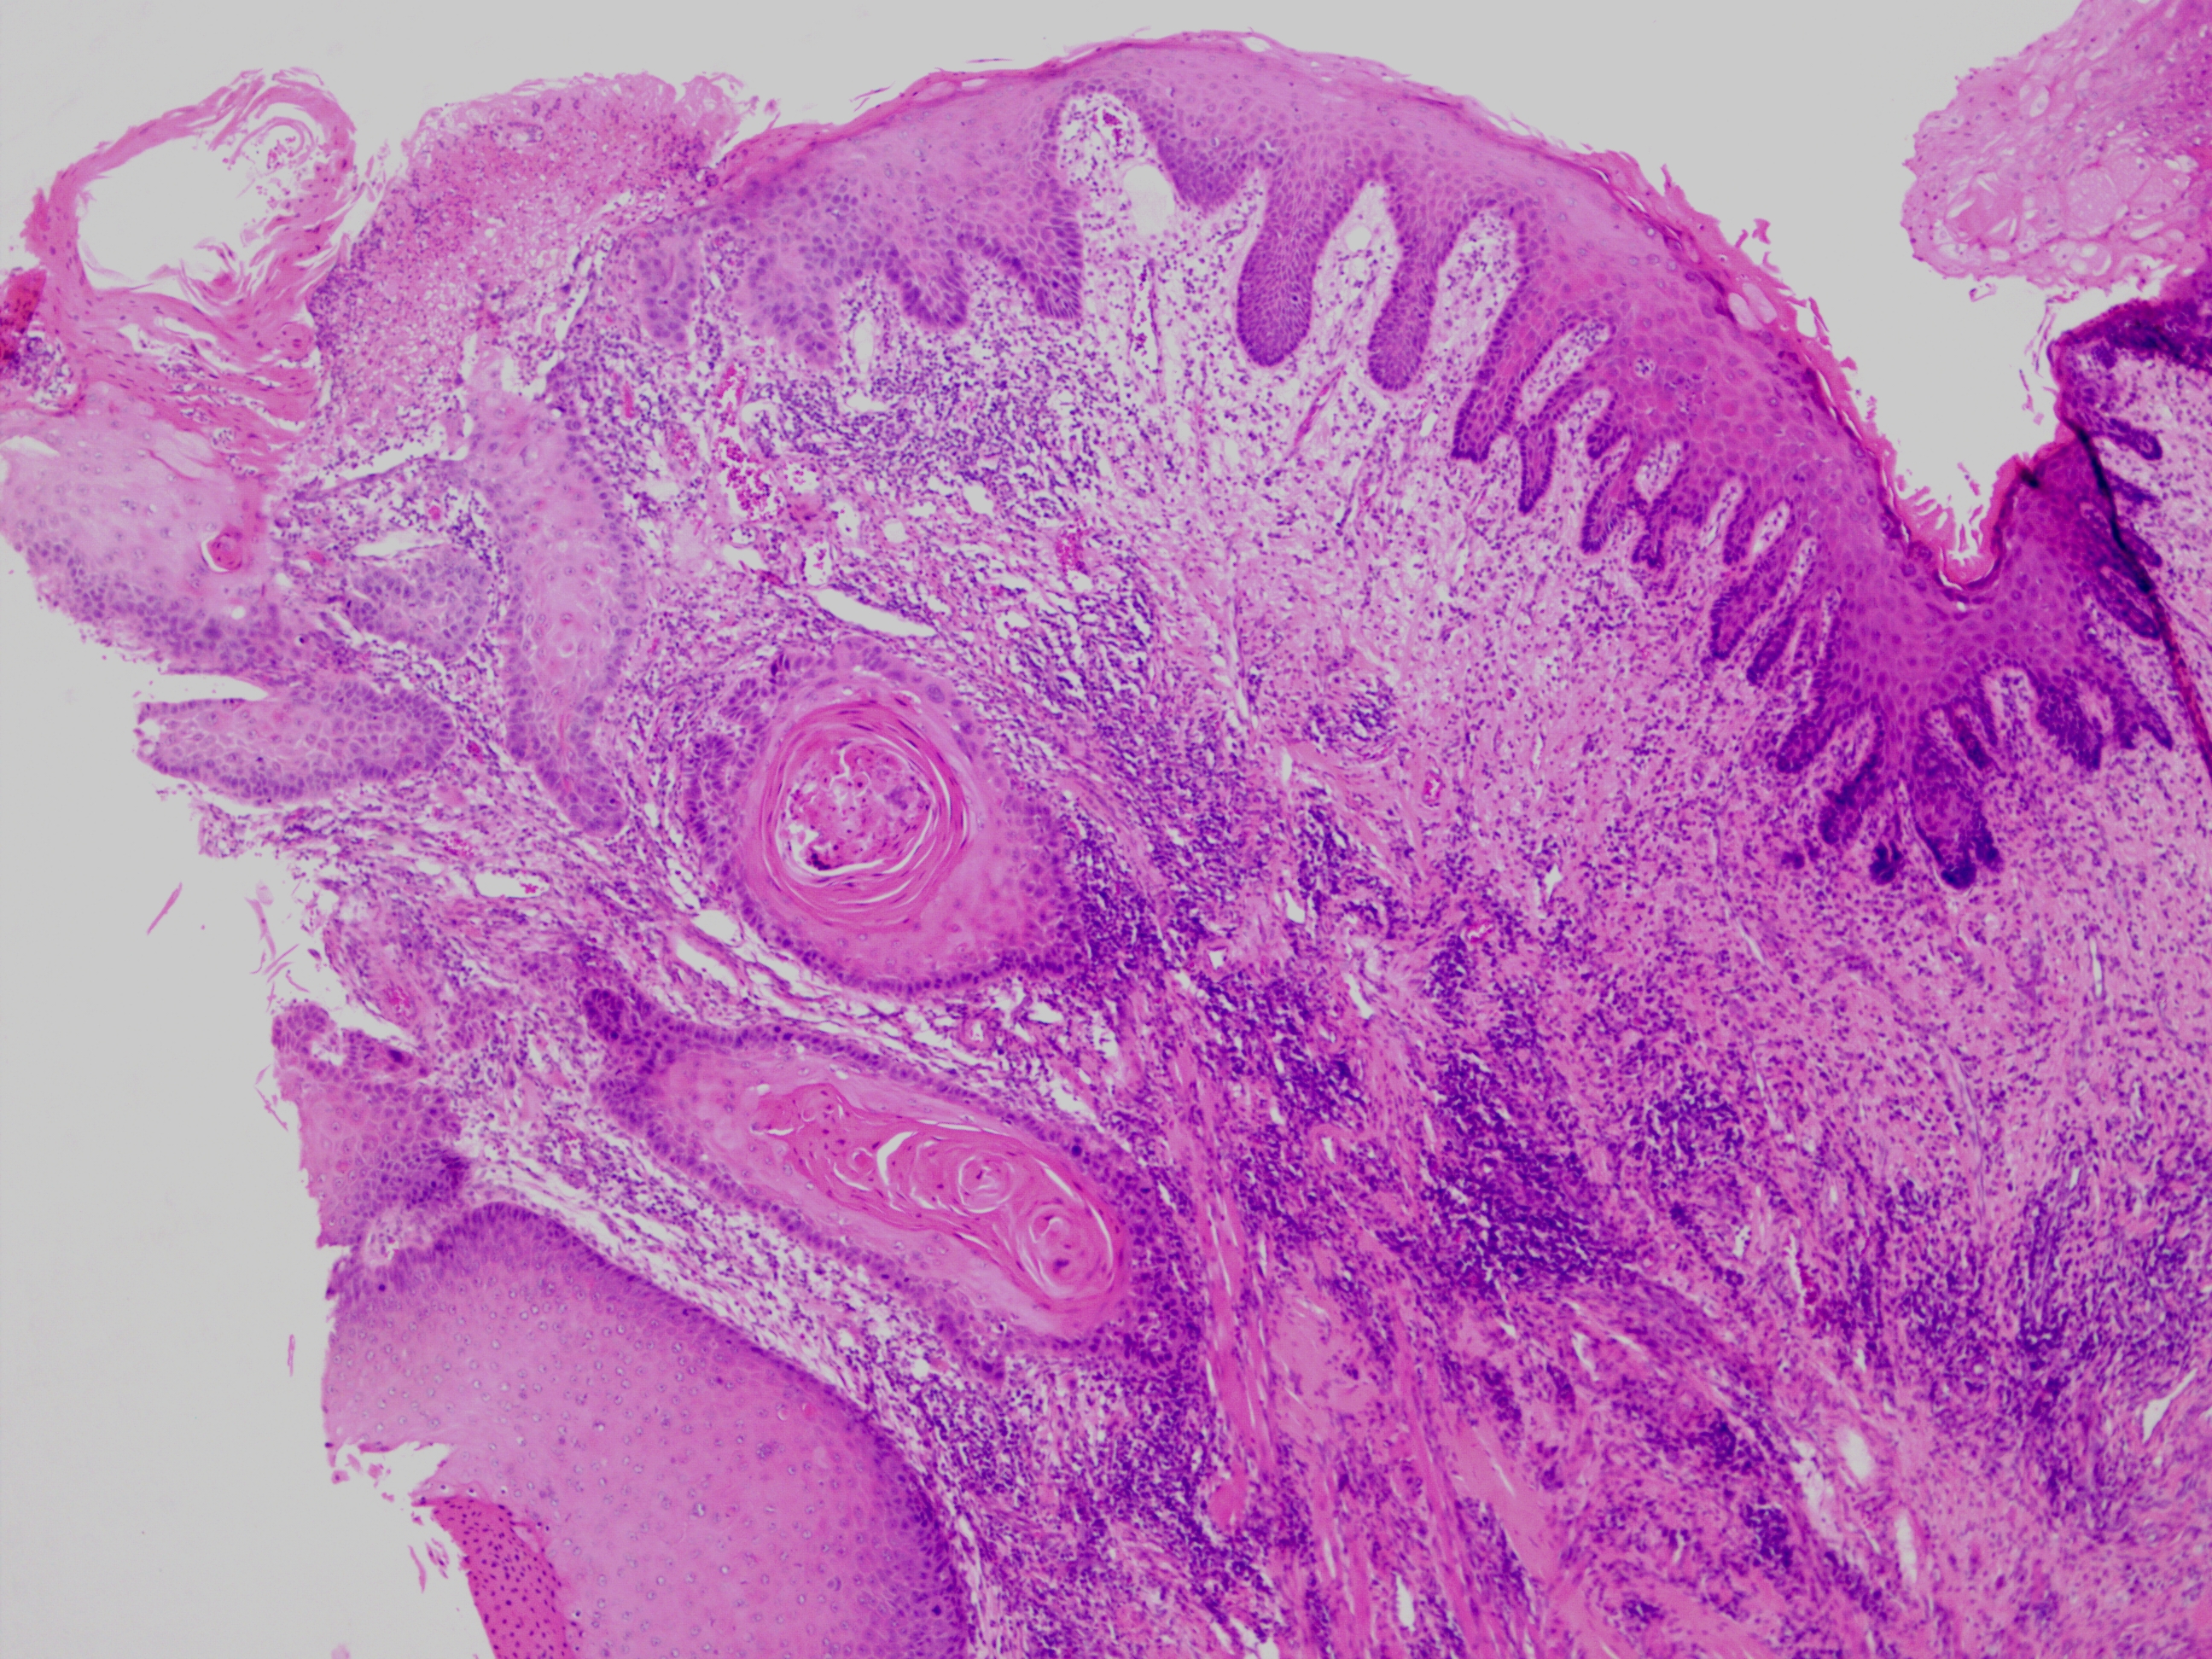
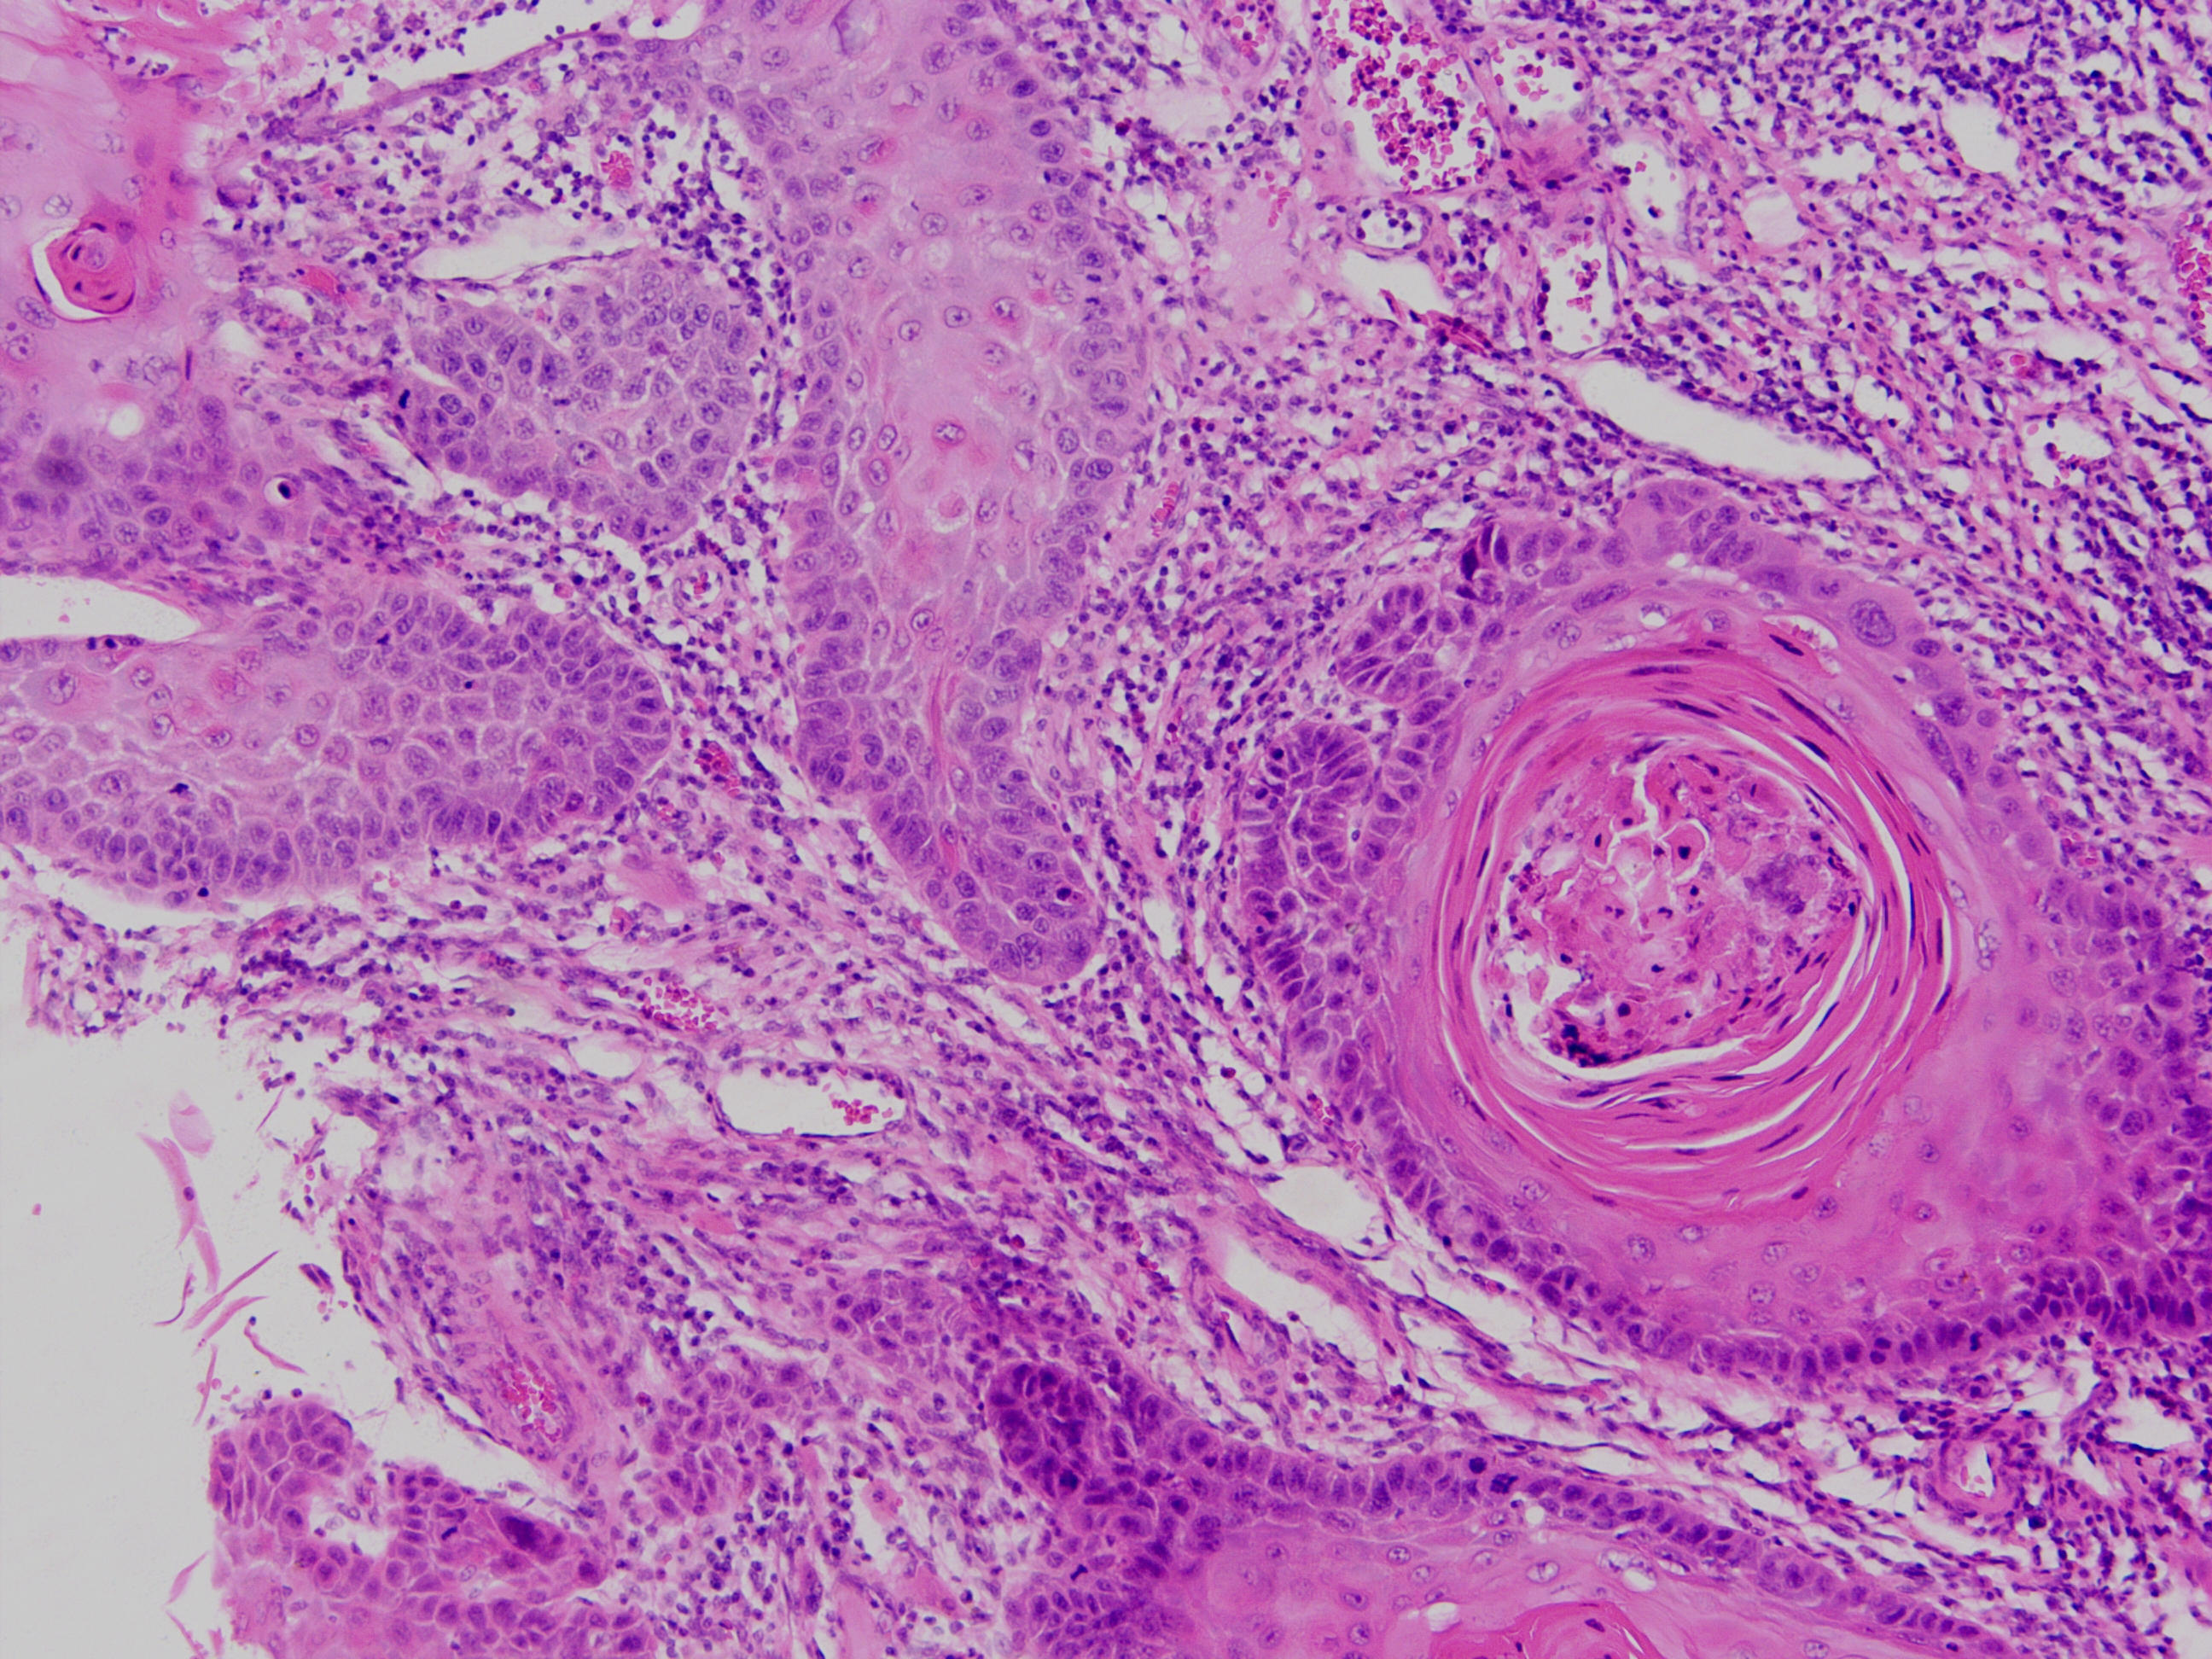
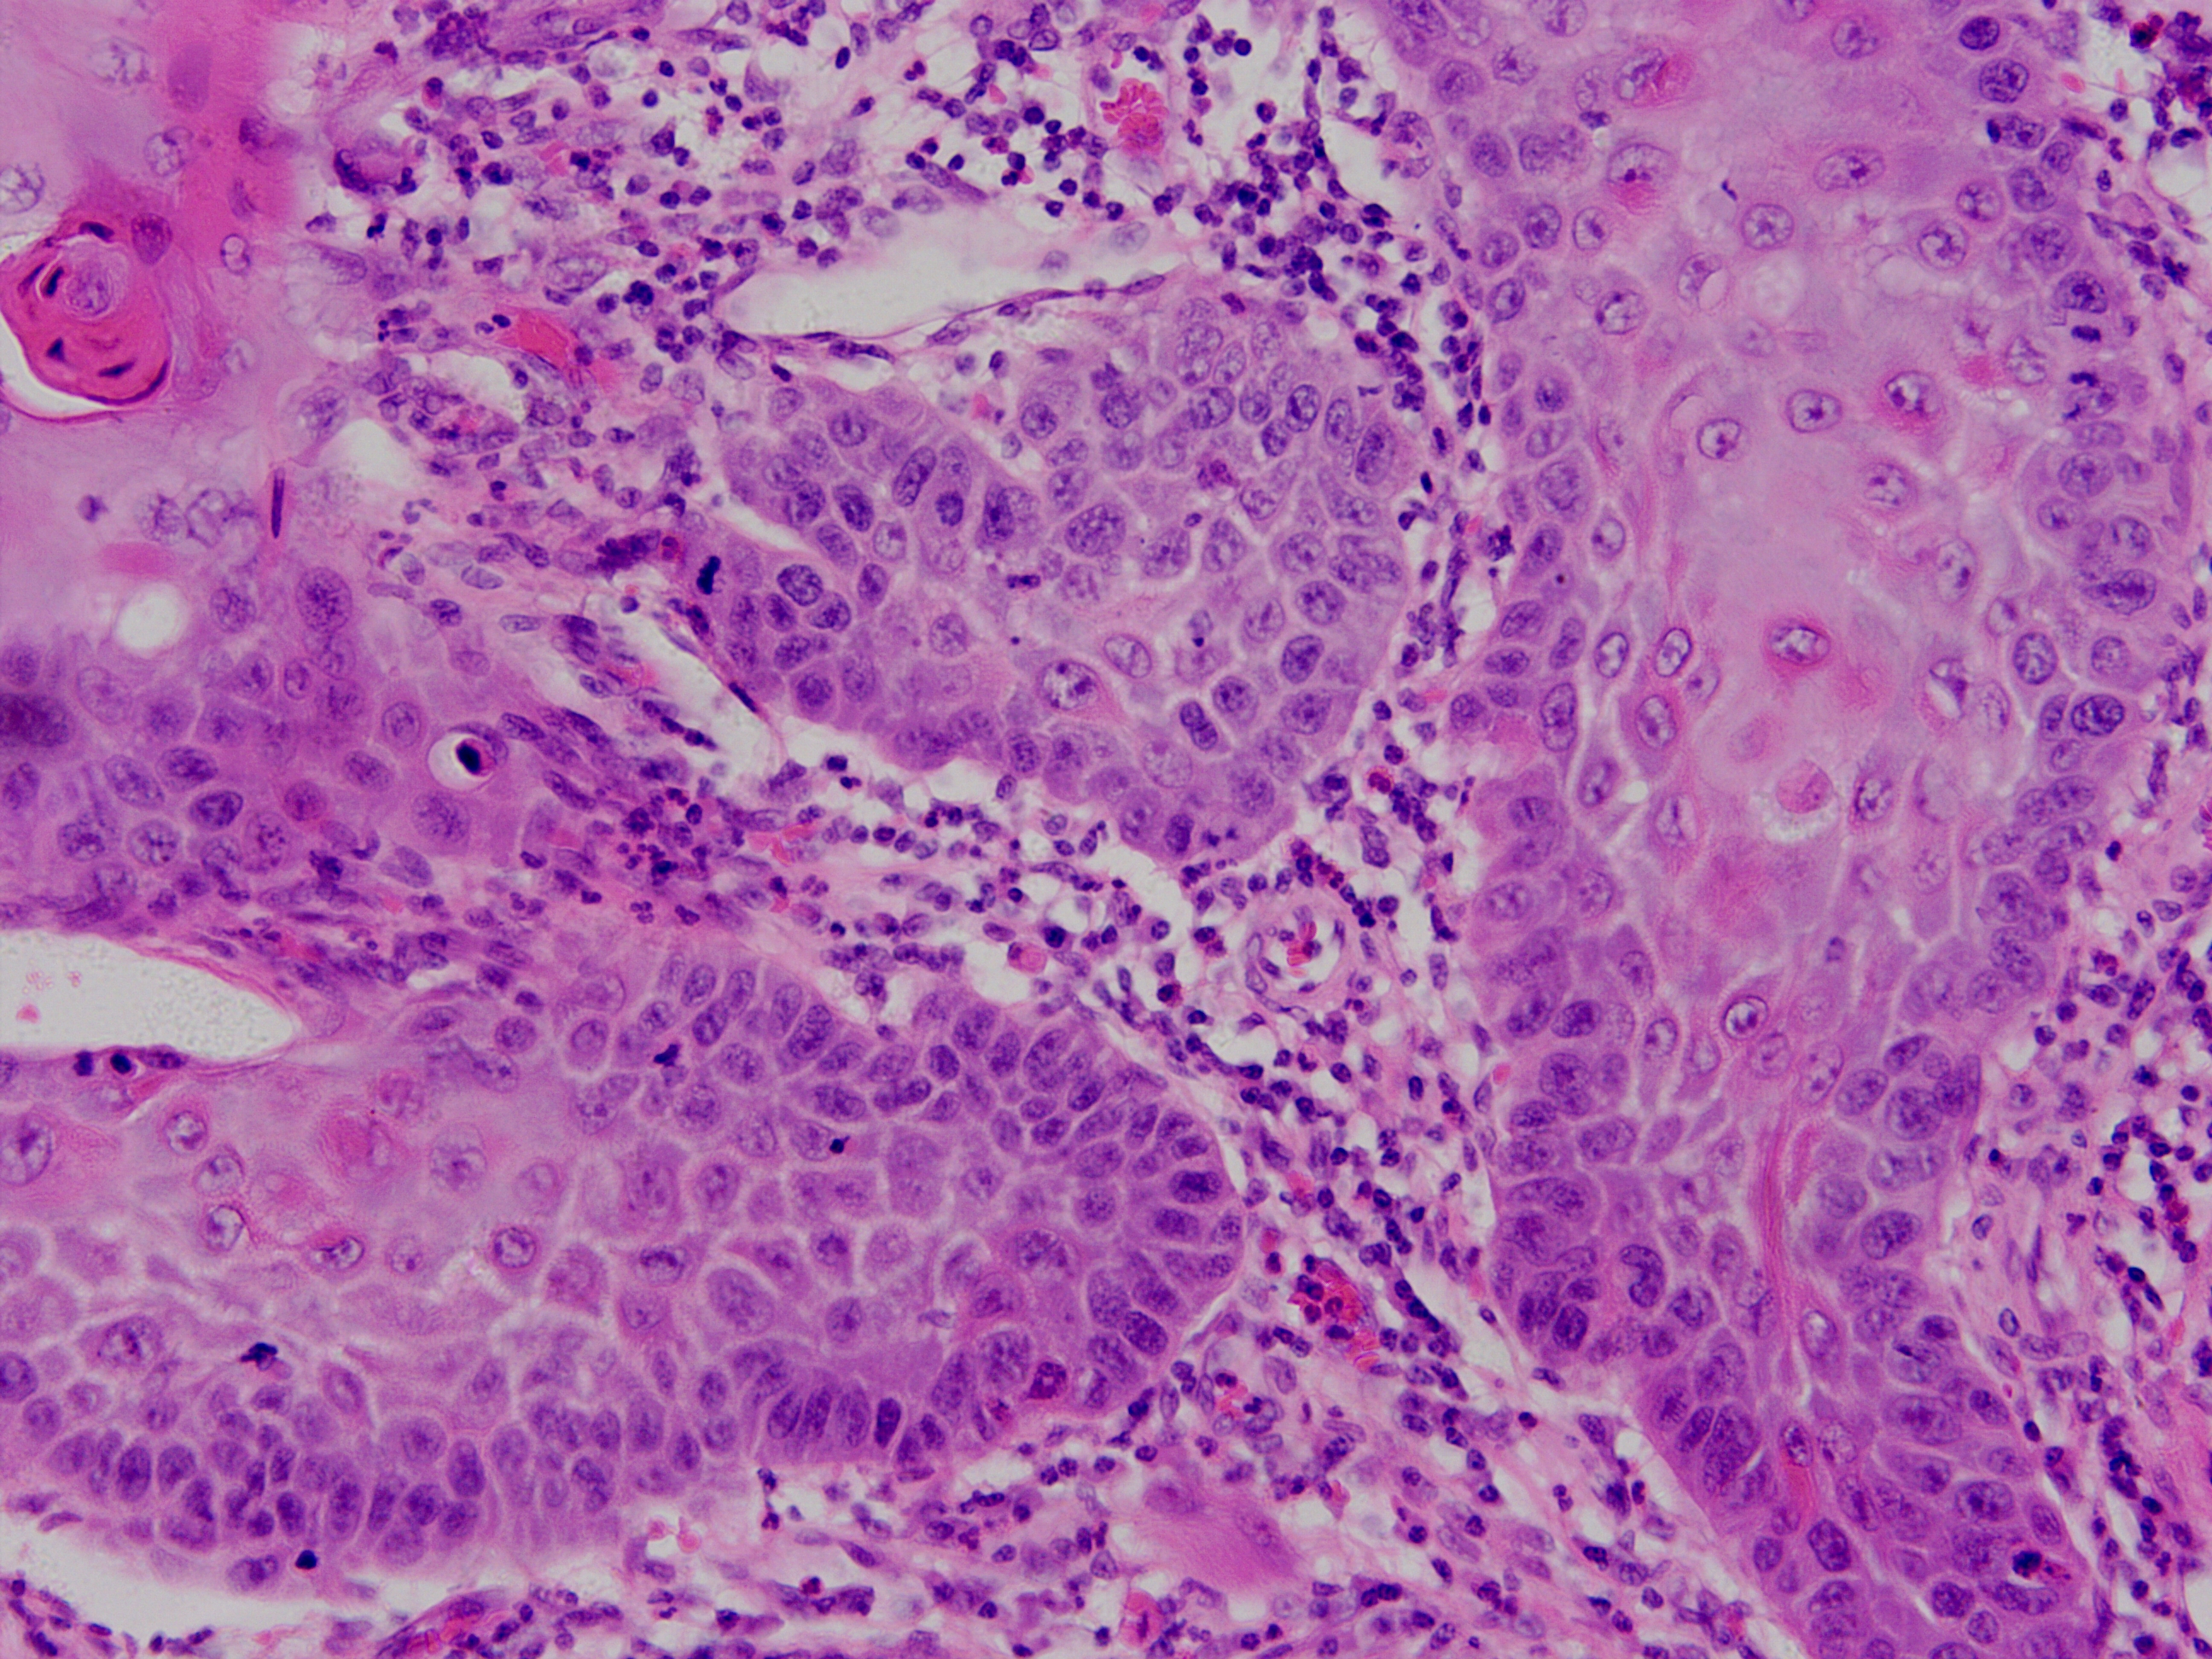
H&E section from the tongue showing the lesion with objectives of 4×, 10× and 20×, in that order.
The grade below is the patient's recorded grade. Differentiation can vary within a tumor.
Pathology gave a diagnosis of oral squamous cell carcinoma, well differentiated.